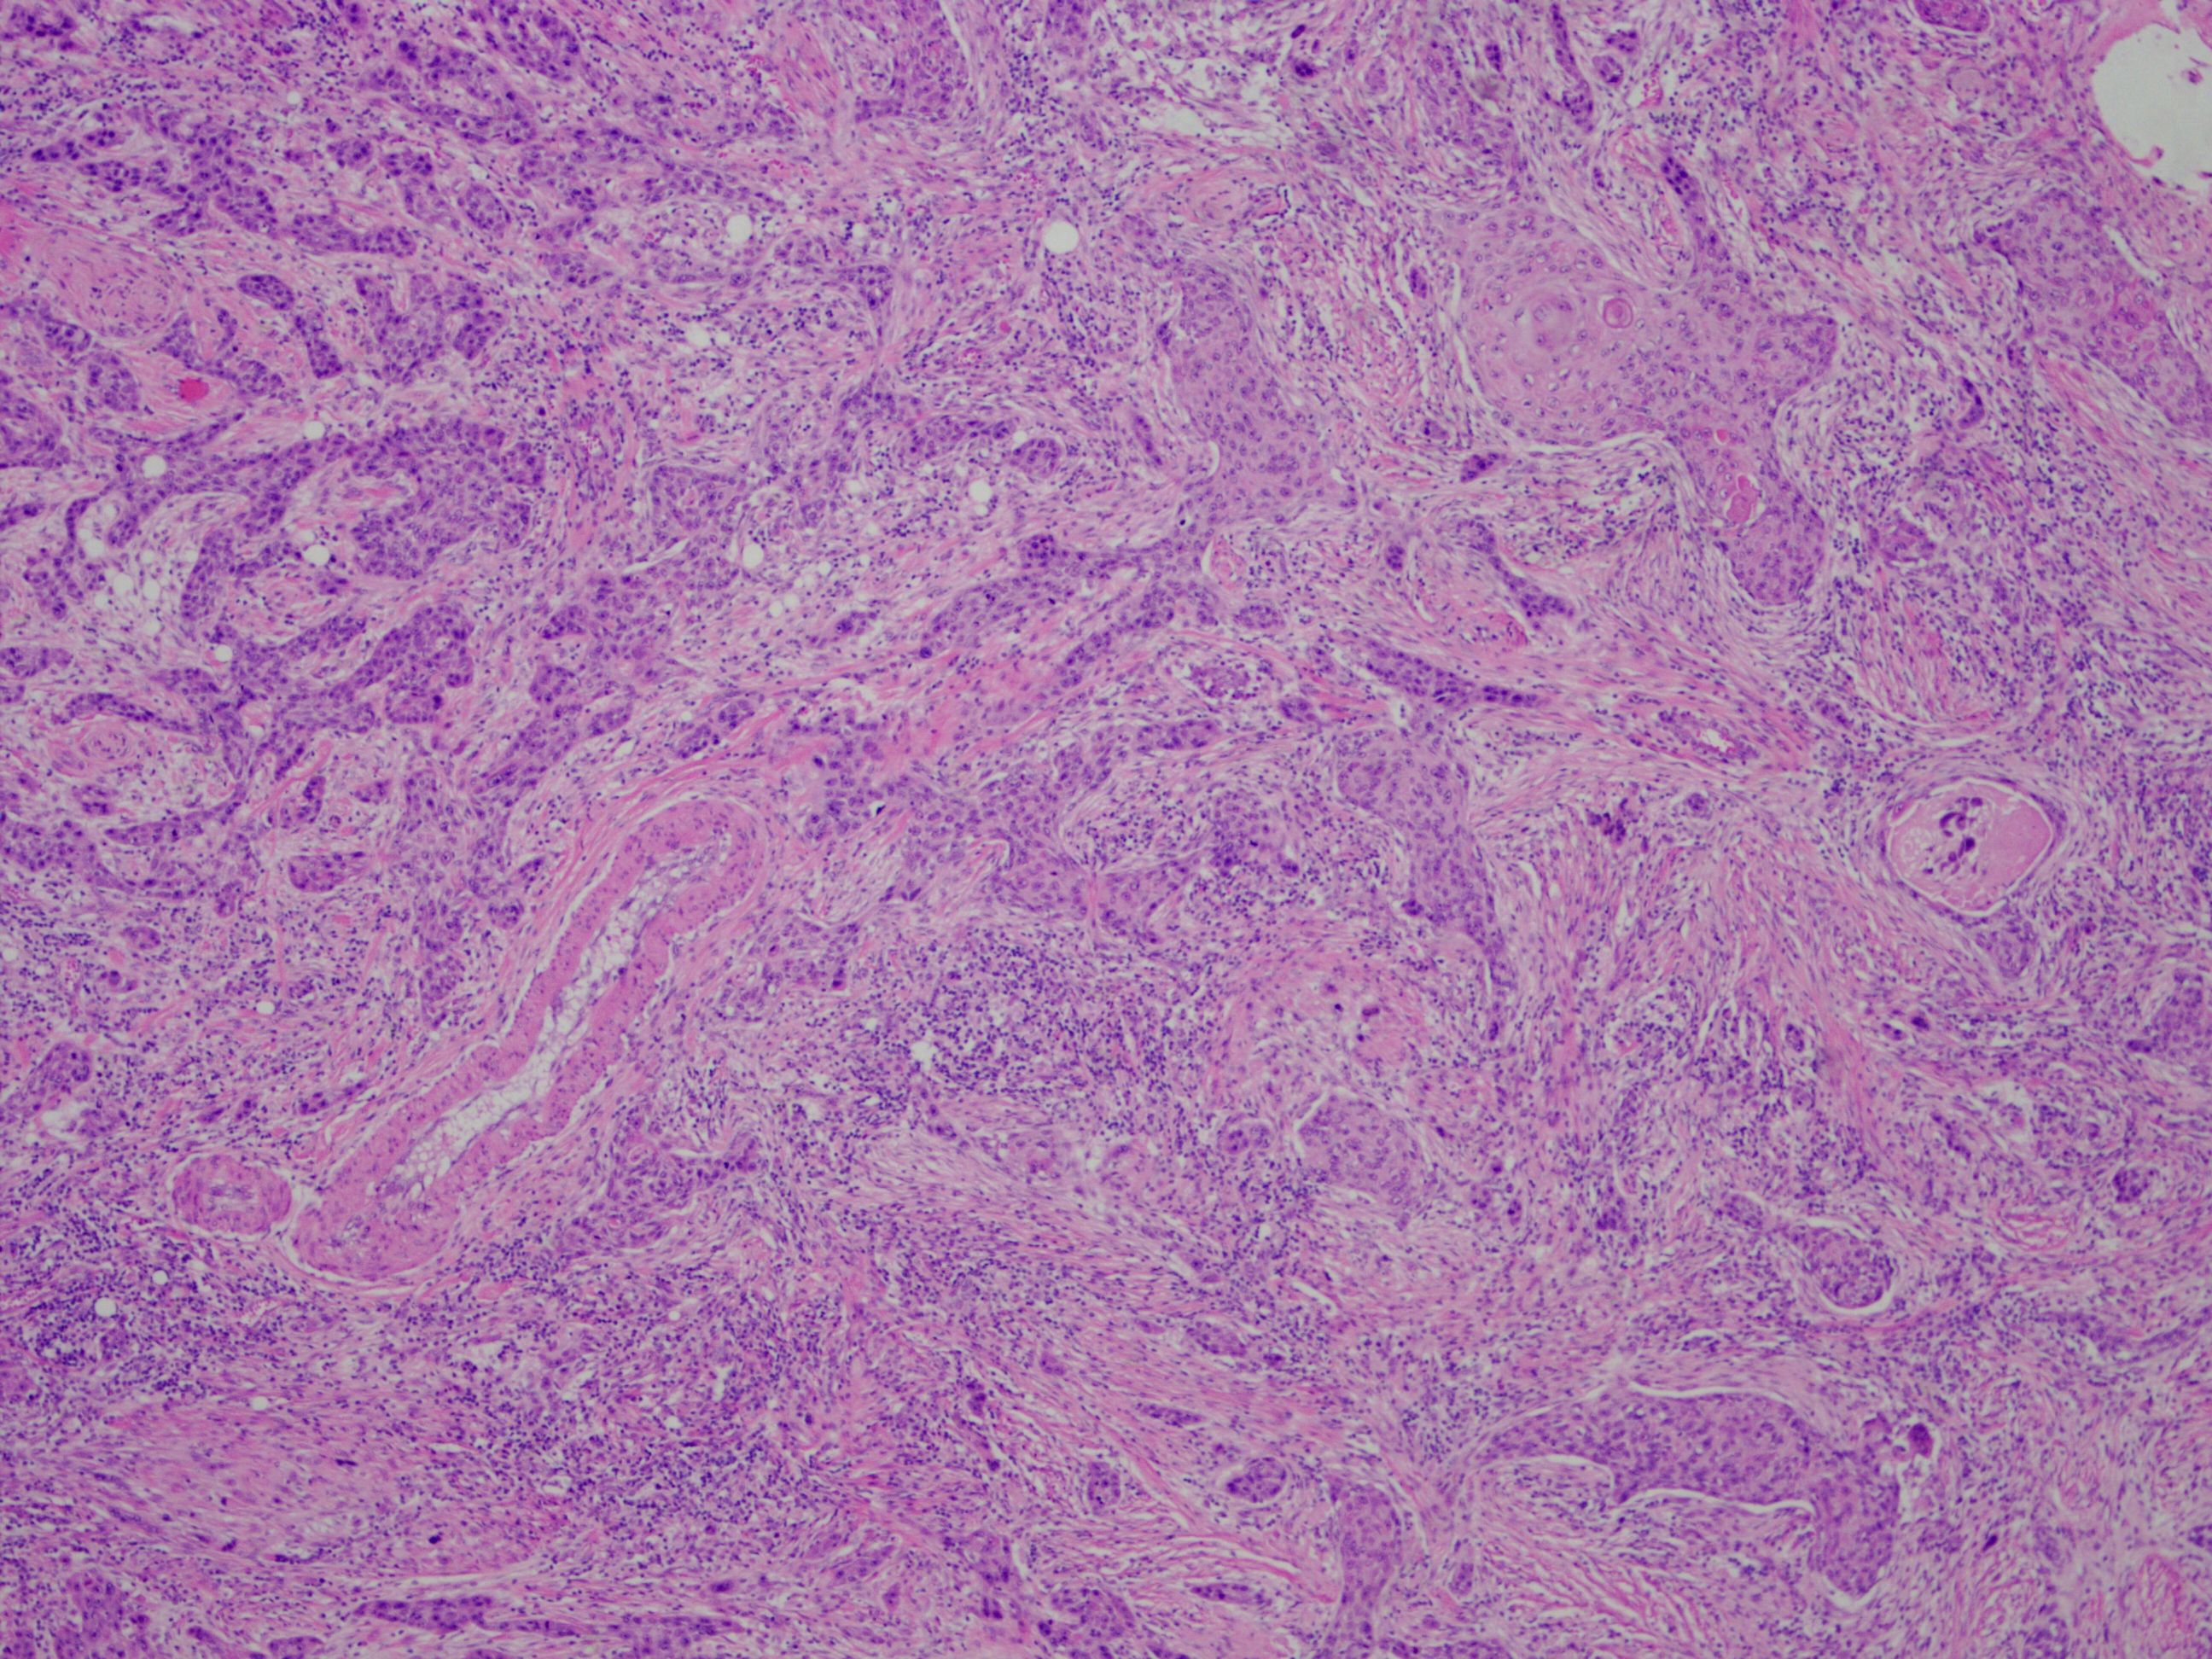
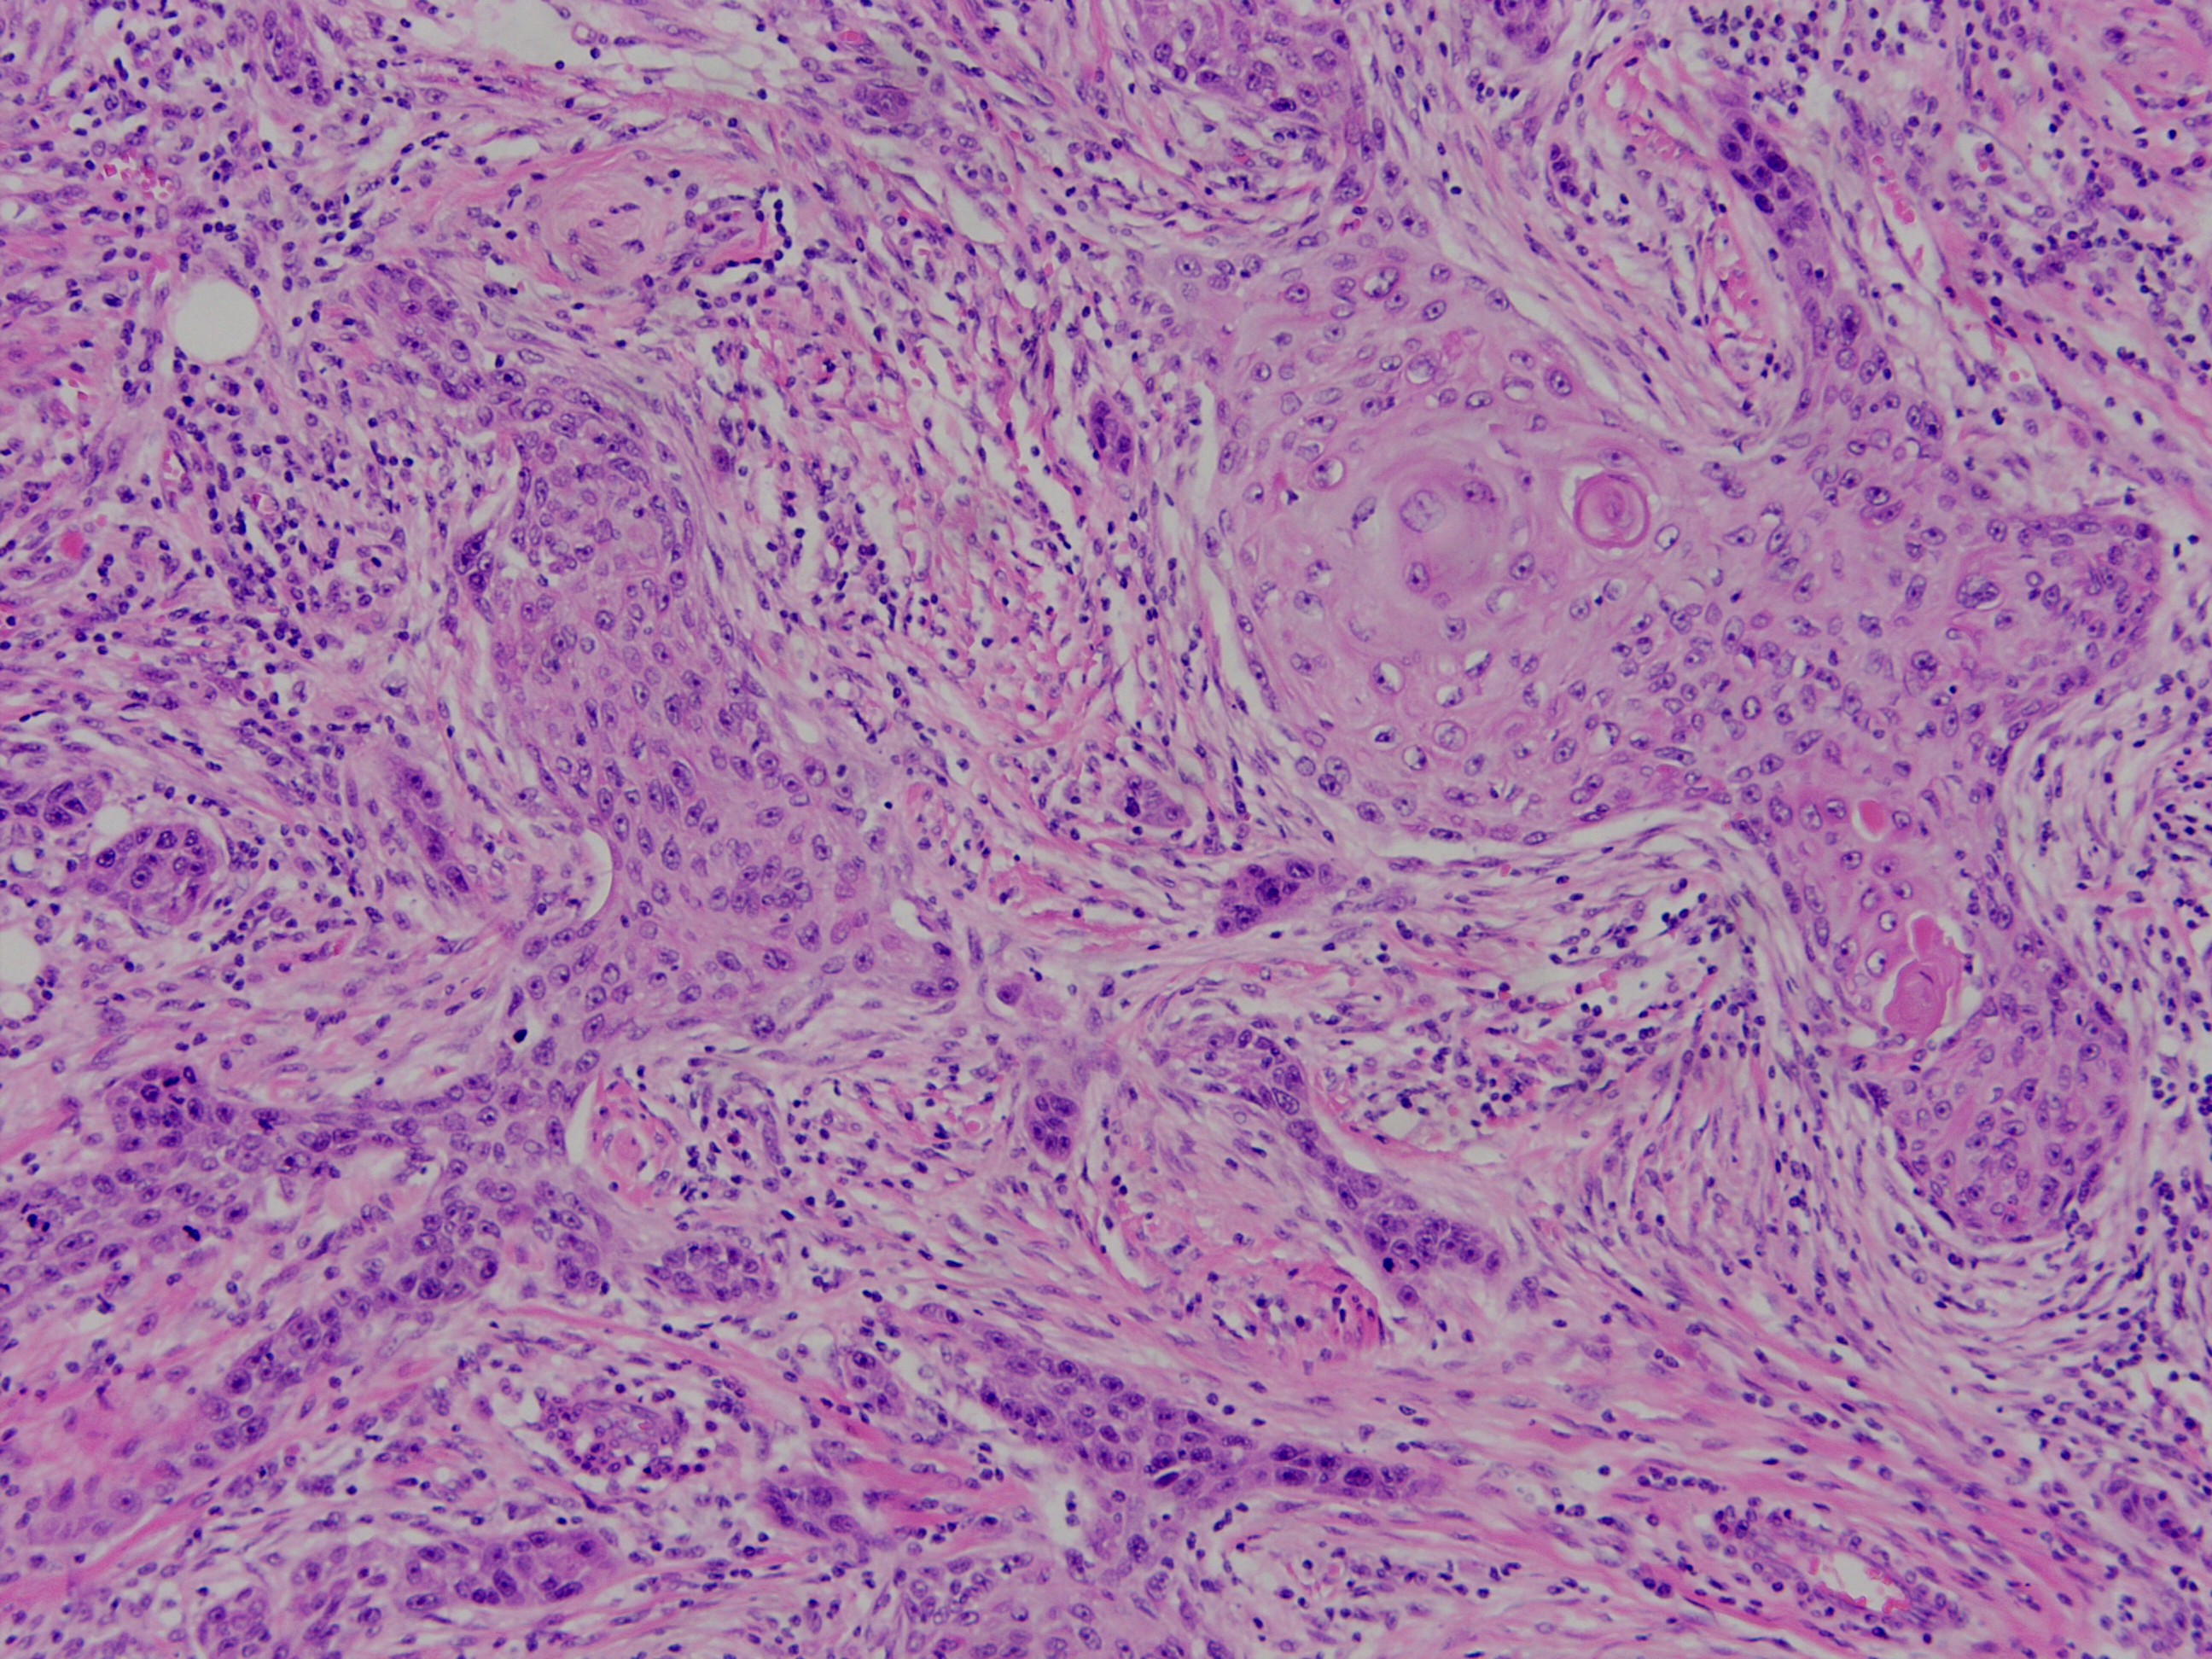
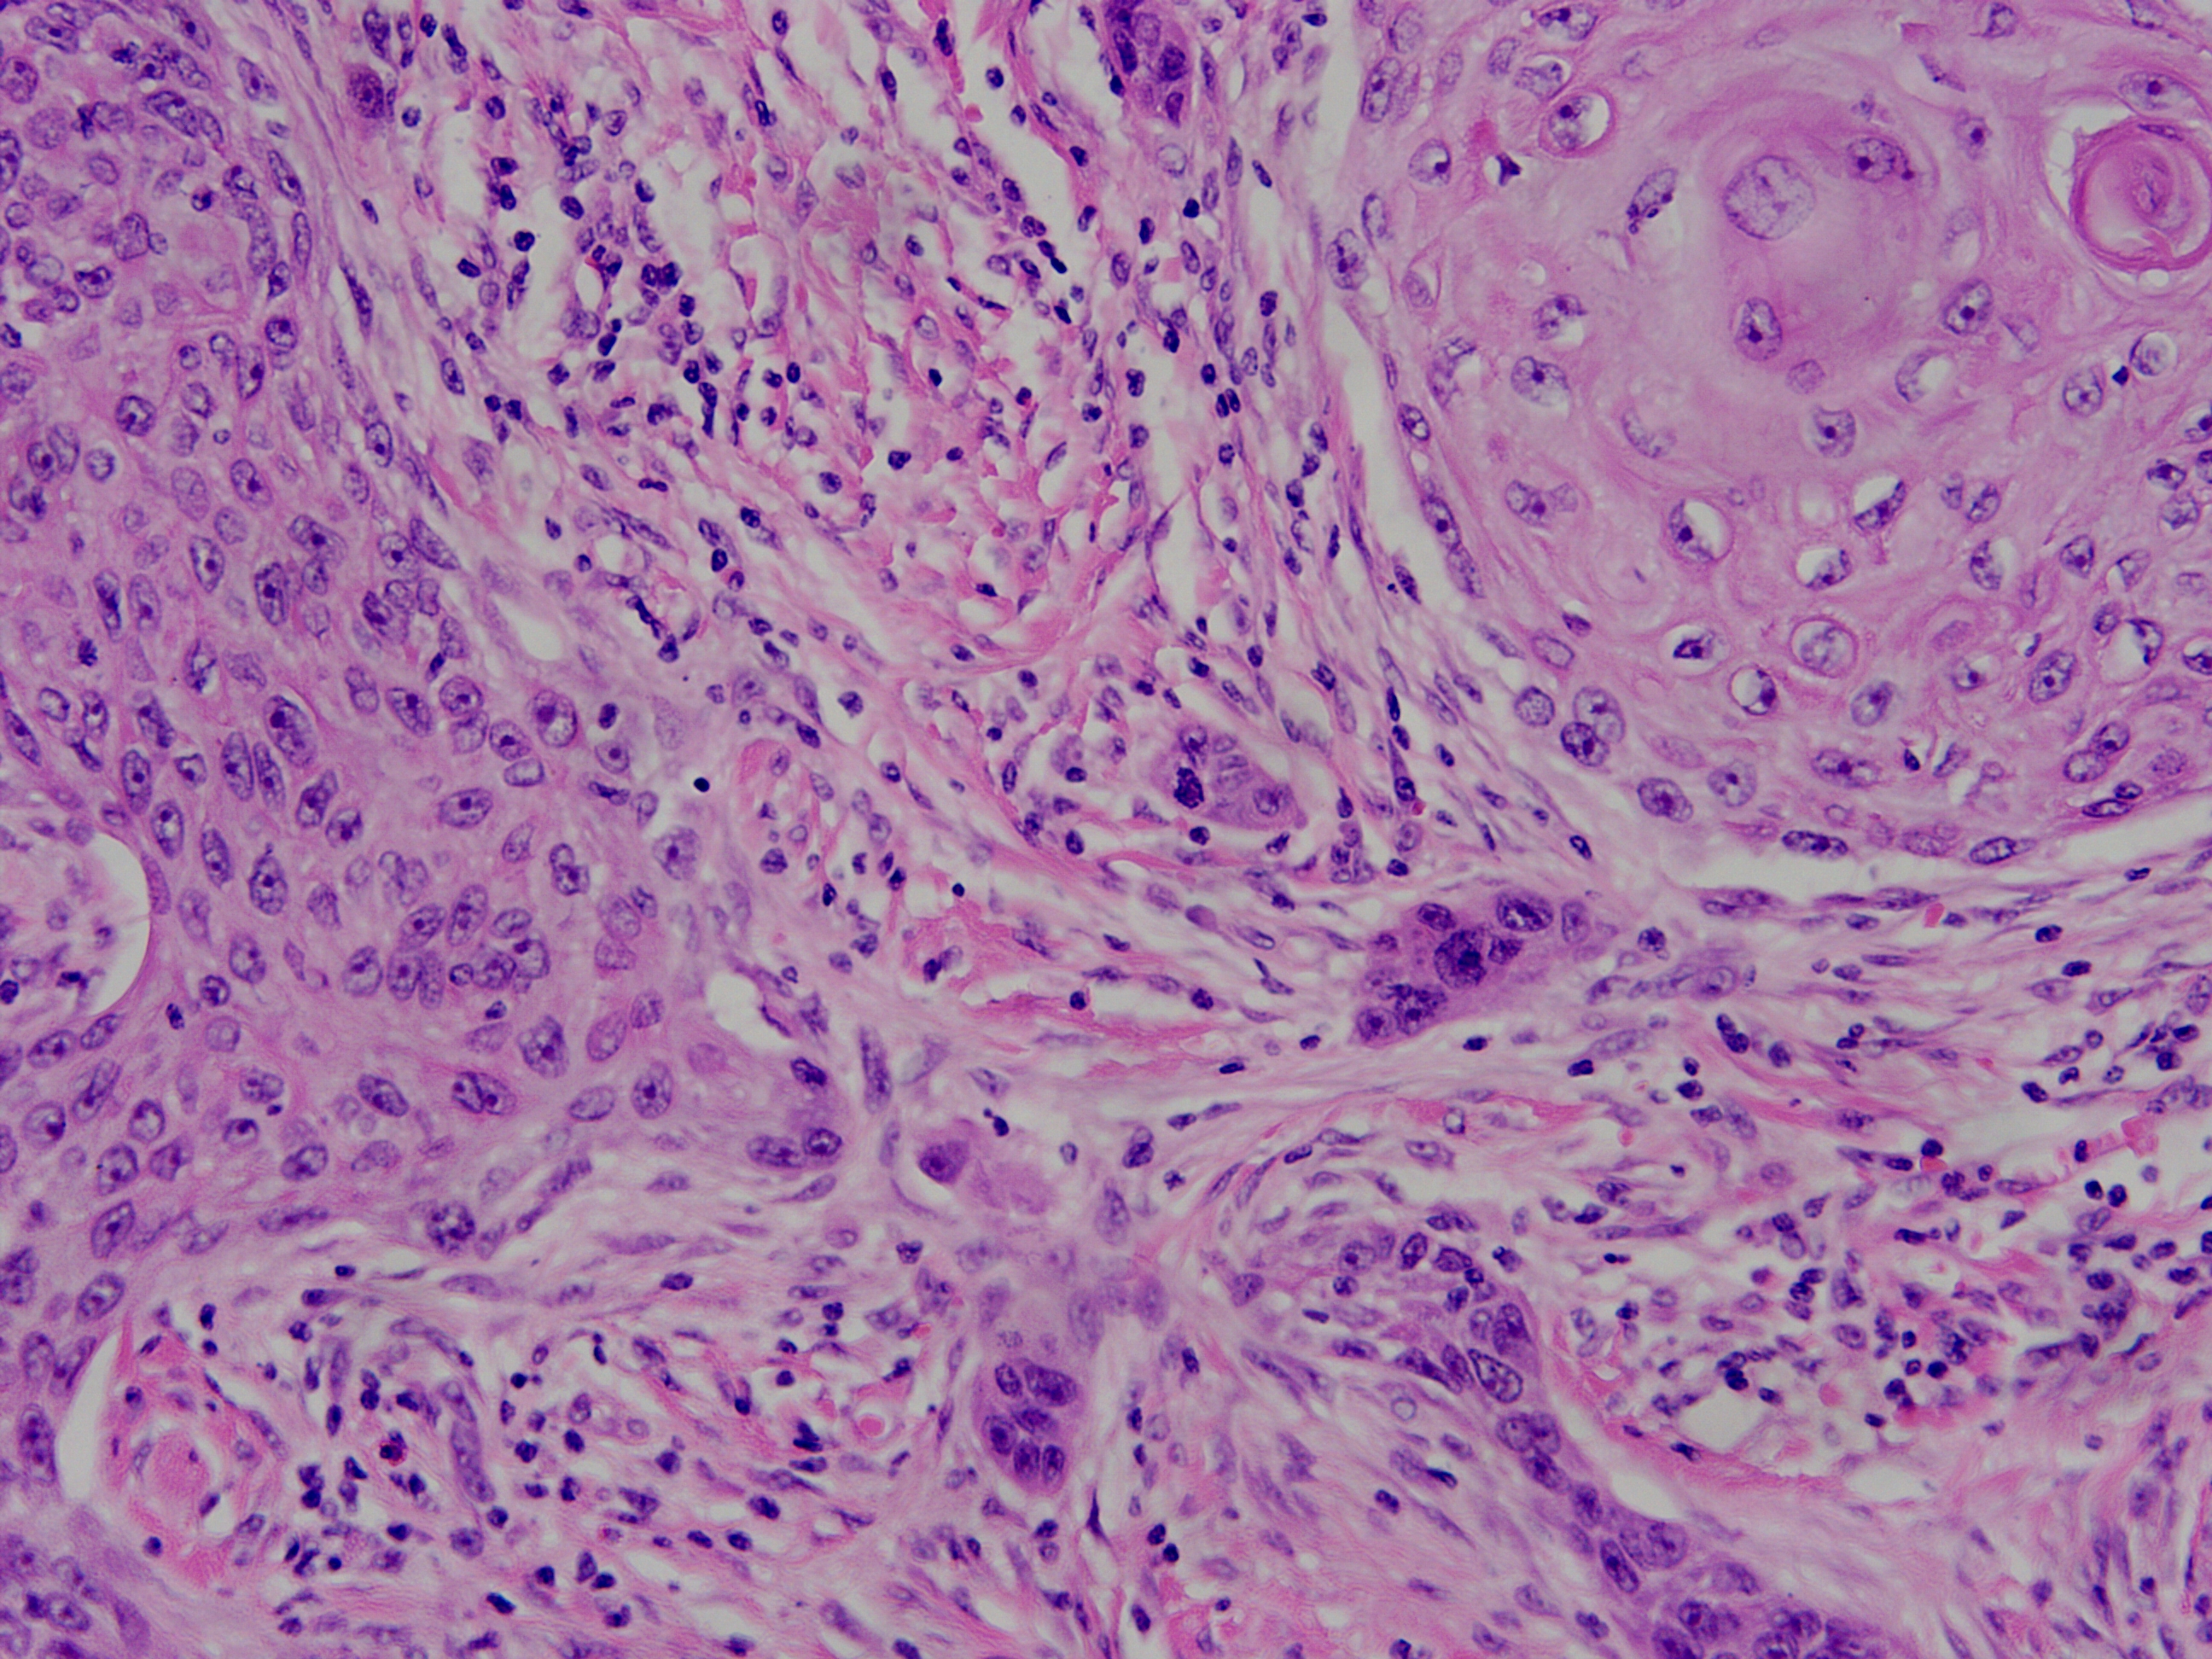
Histology of a lesion of the tongue (H&E). The pathologist photographed the central part of the tumor at original magnifications of x40, x100 and x200, in that order.
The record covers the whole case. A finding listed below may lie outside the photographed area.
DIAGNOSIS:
Well differentiated oral squamous cell carcinoma.
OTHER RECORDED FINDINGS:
Recorded findings include perineural invasion. No evidence of vascular invasion or regional lymph node metastasis is recorded. The surgical margin was clear of tumor.